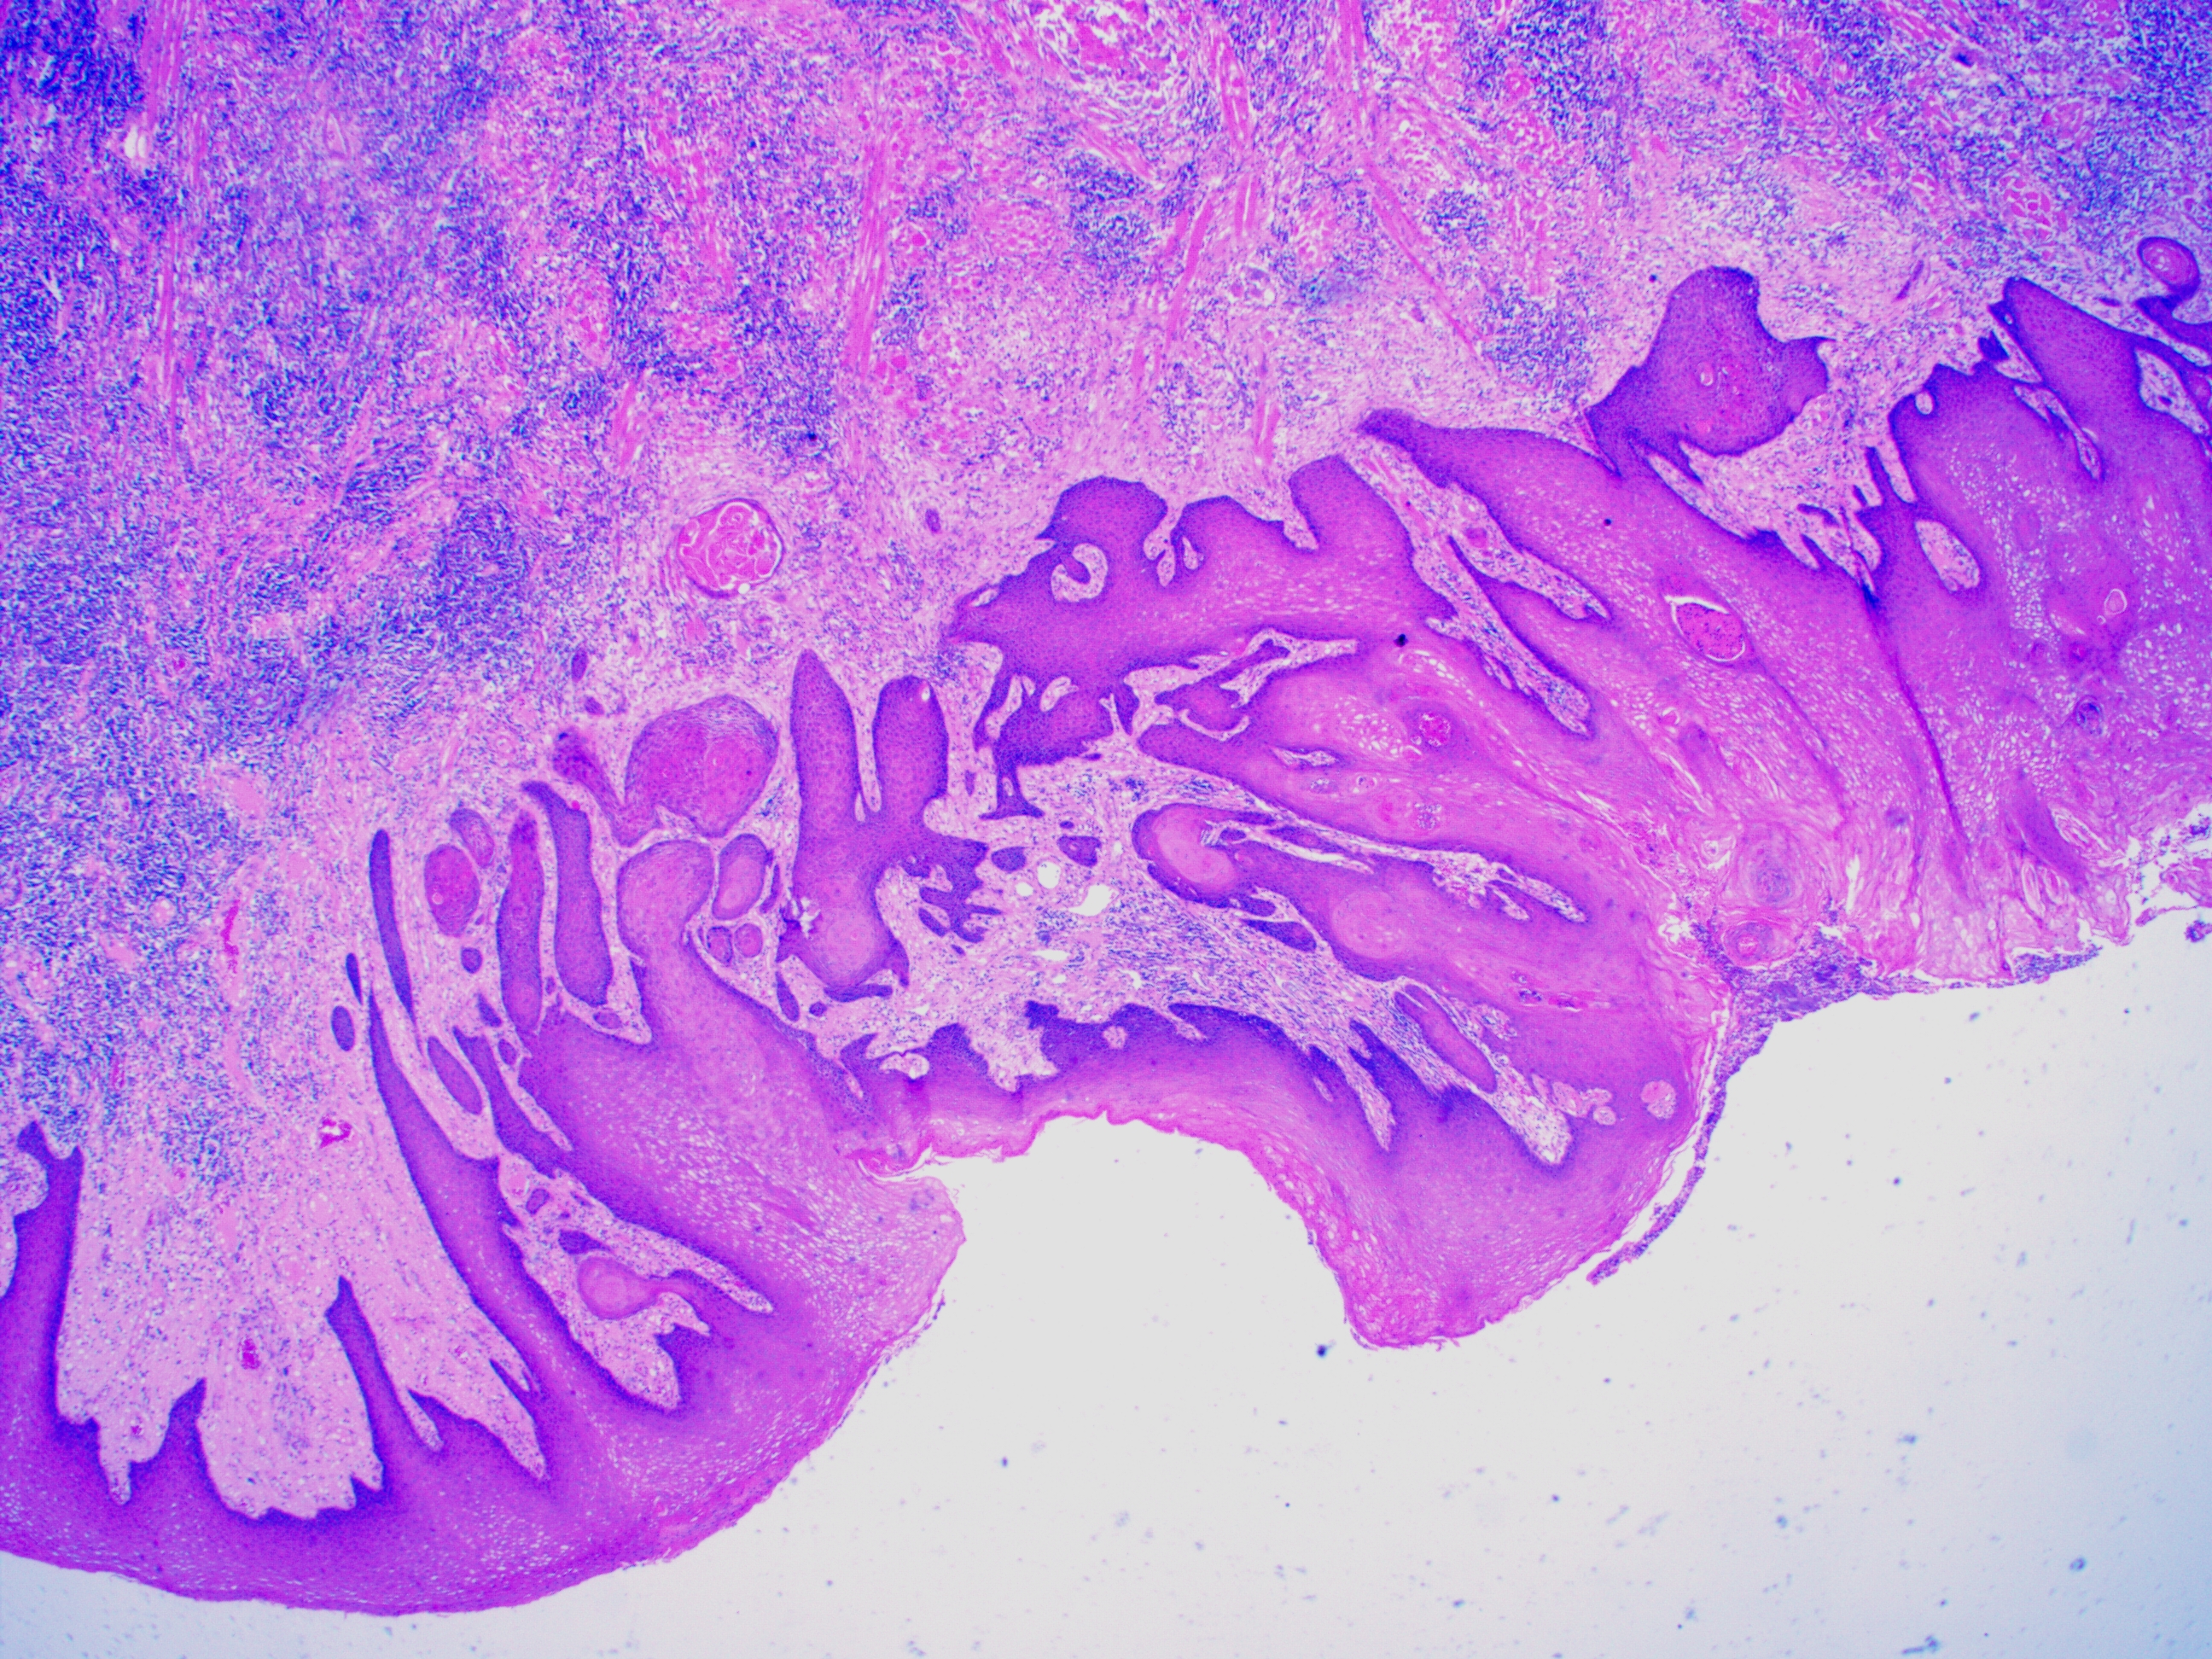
Above: original magnification x20.
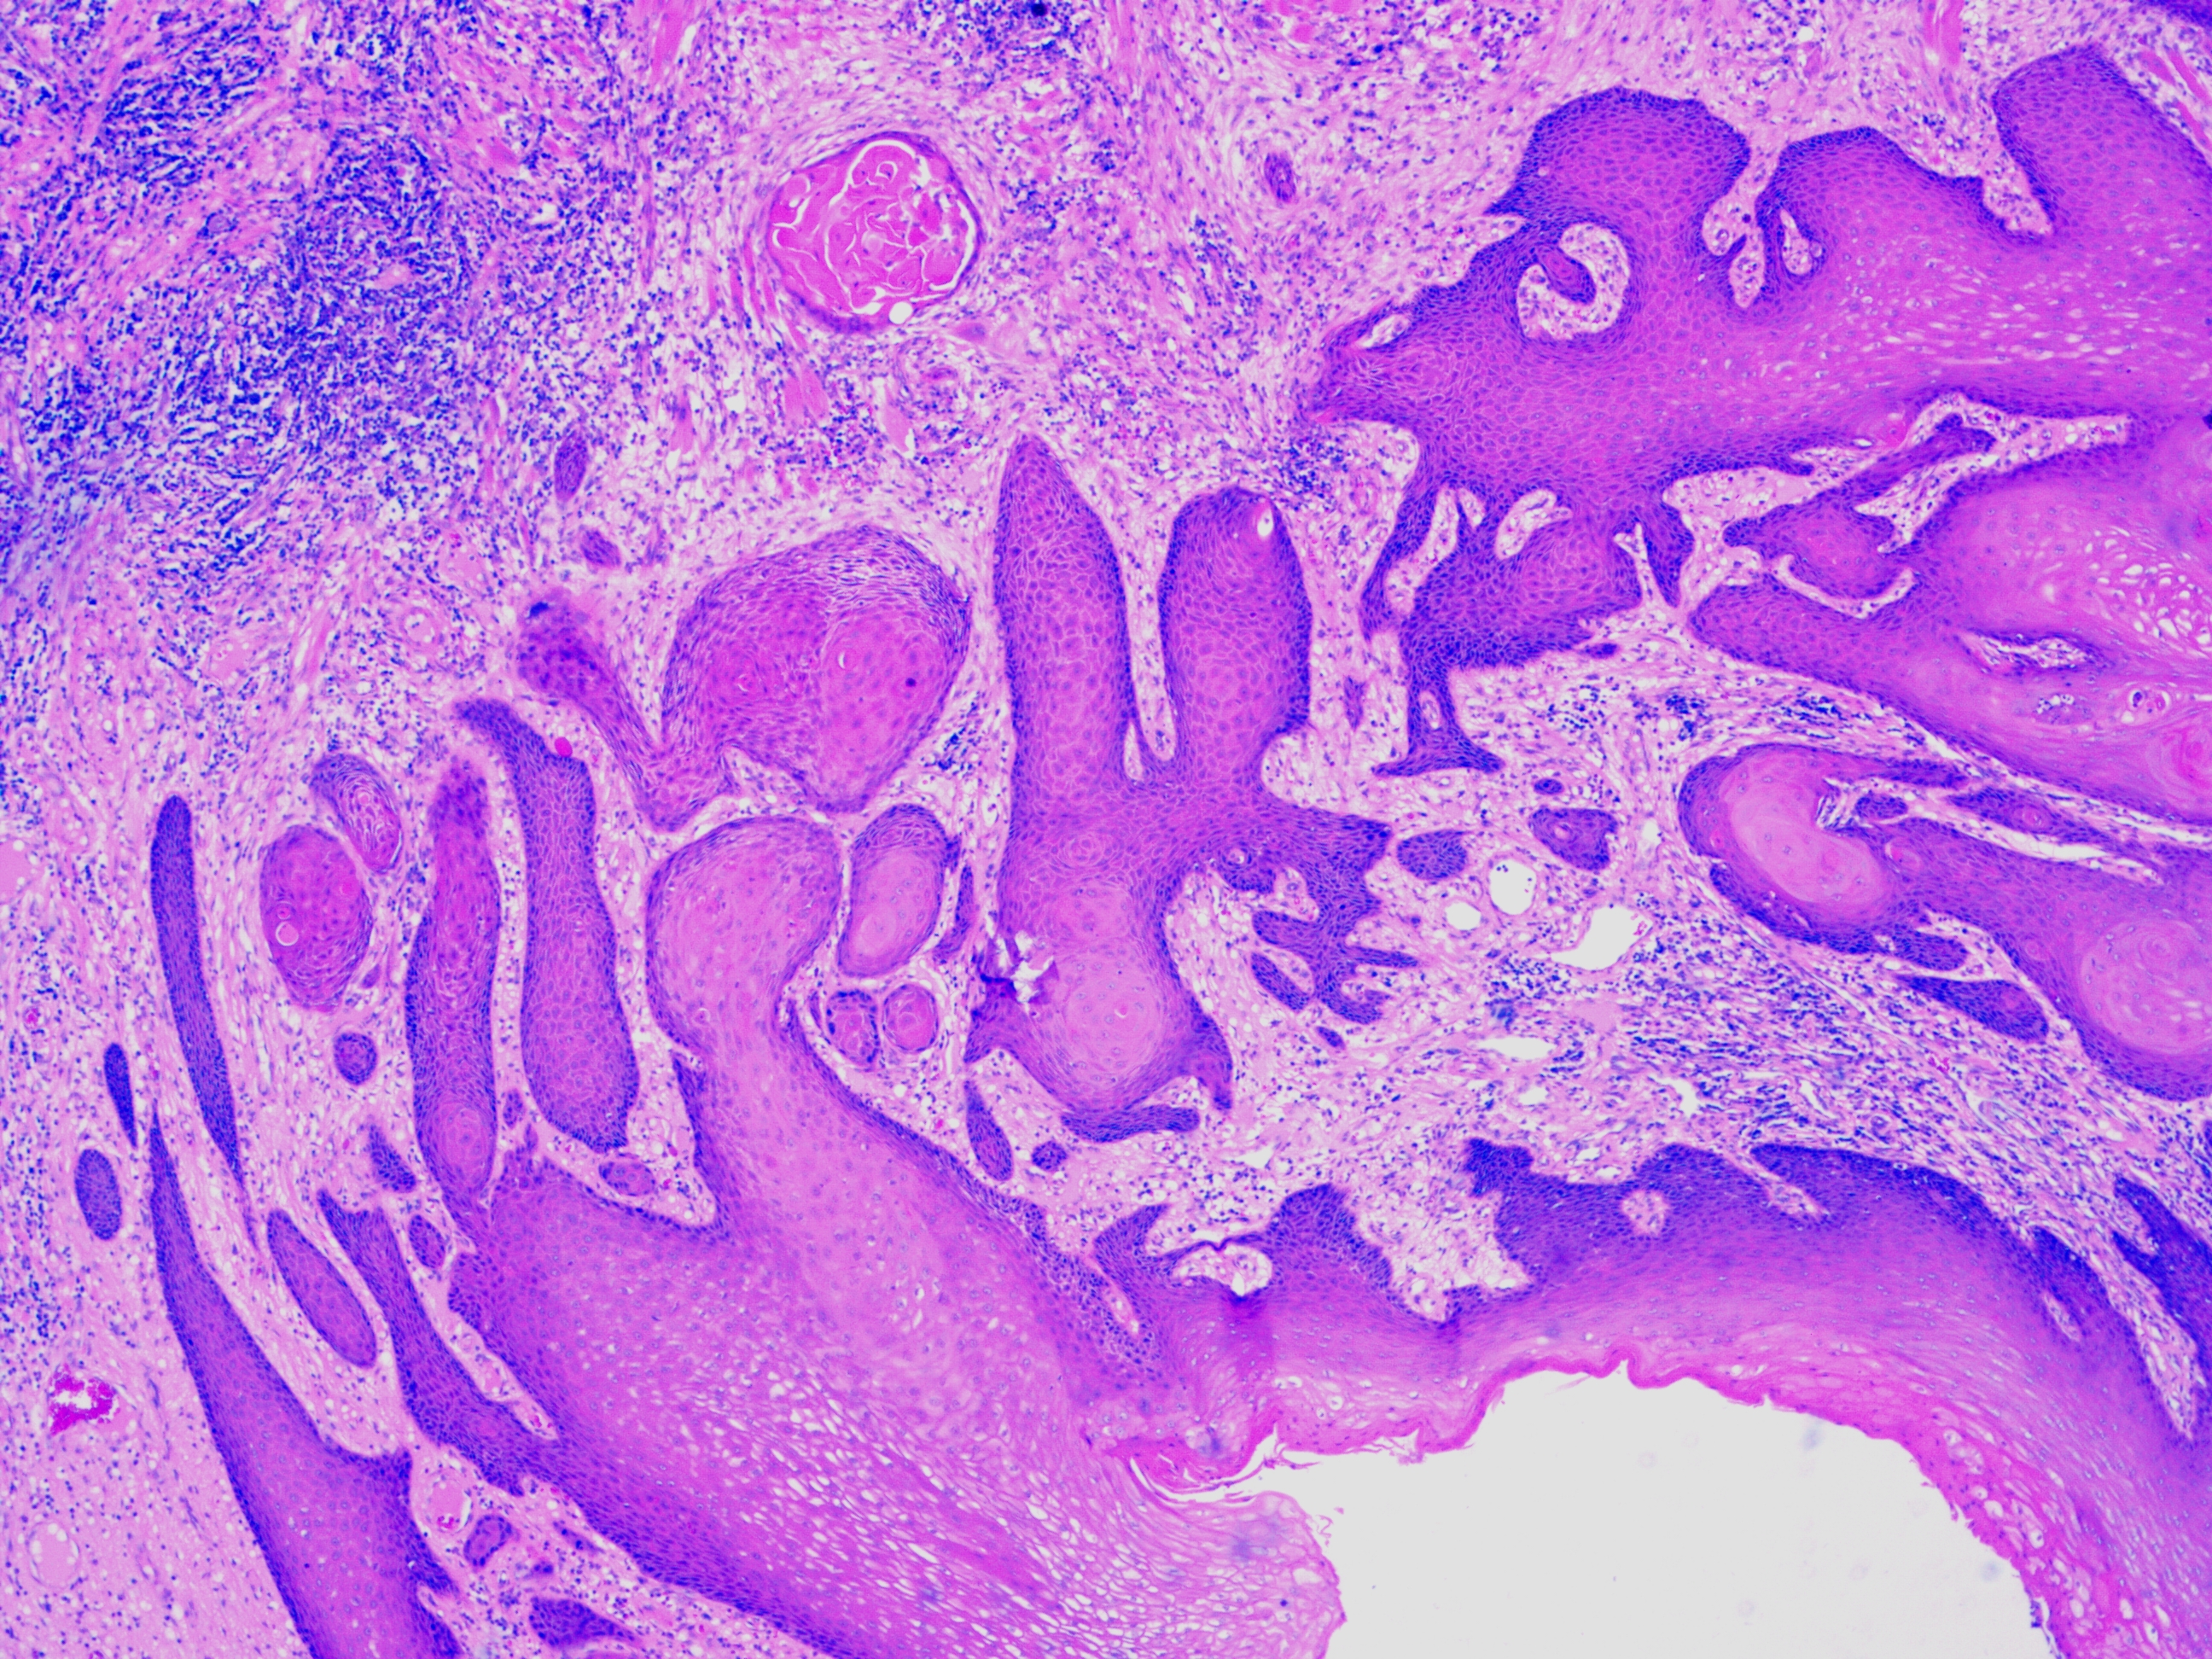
Above: original magnification x40.
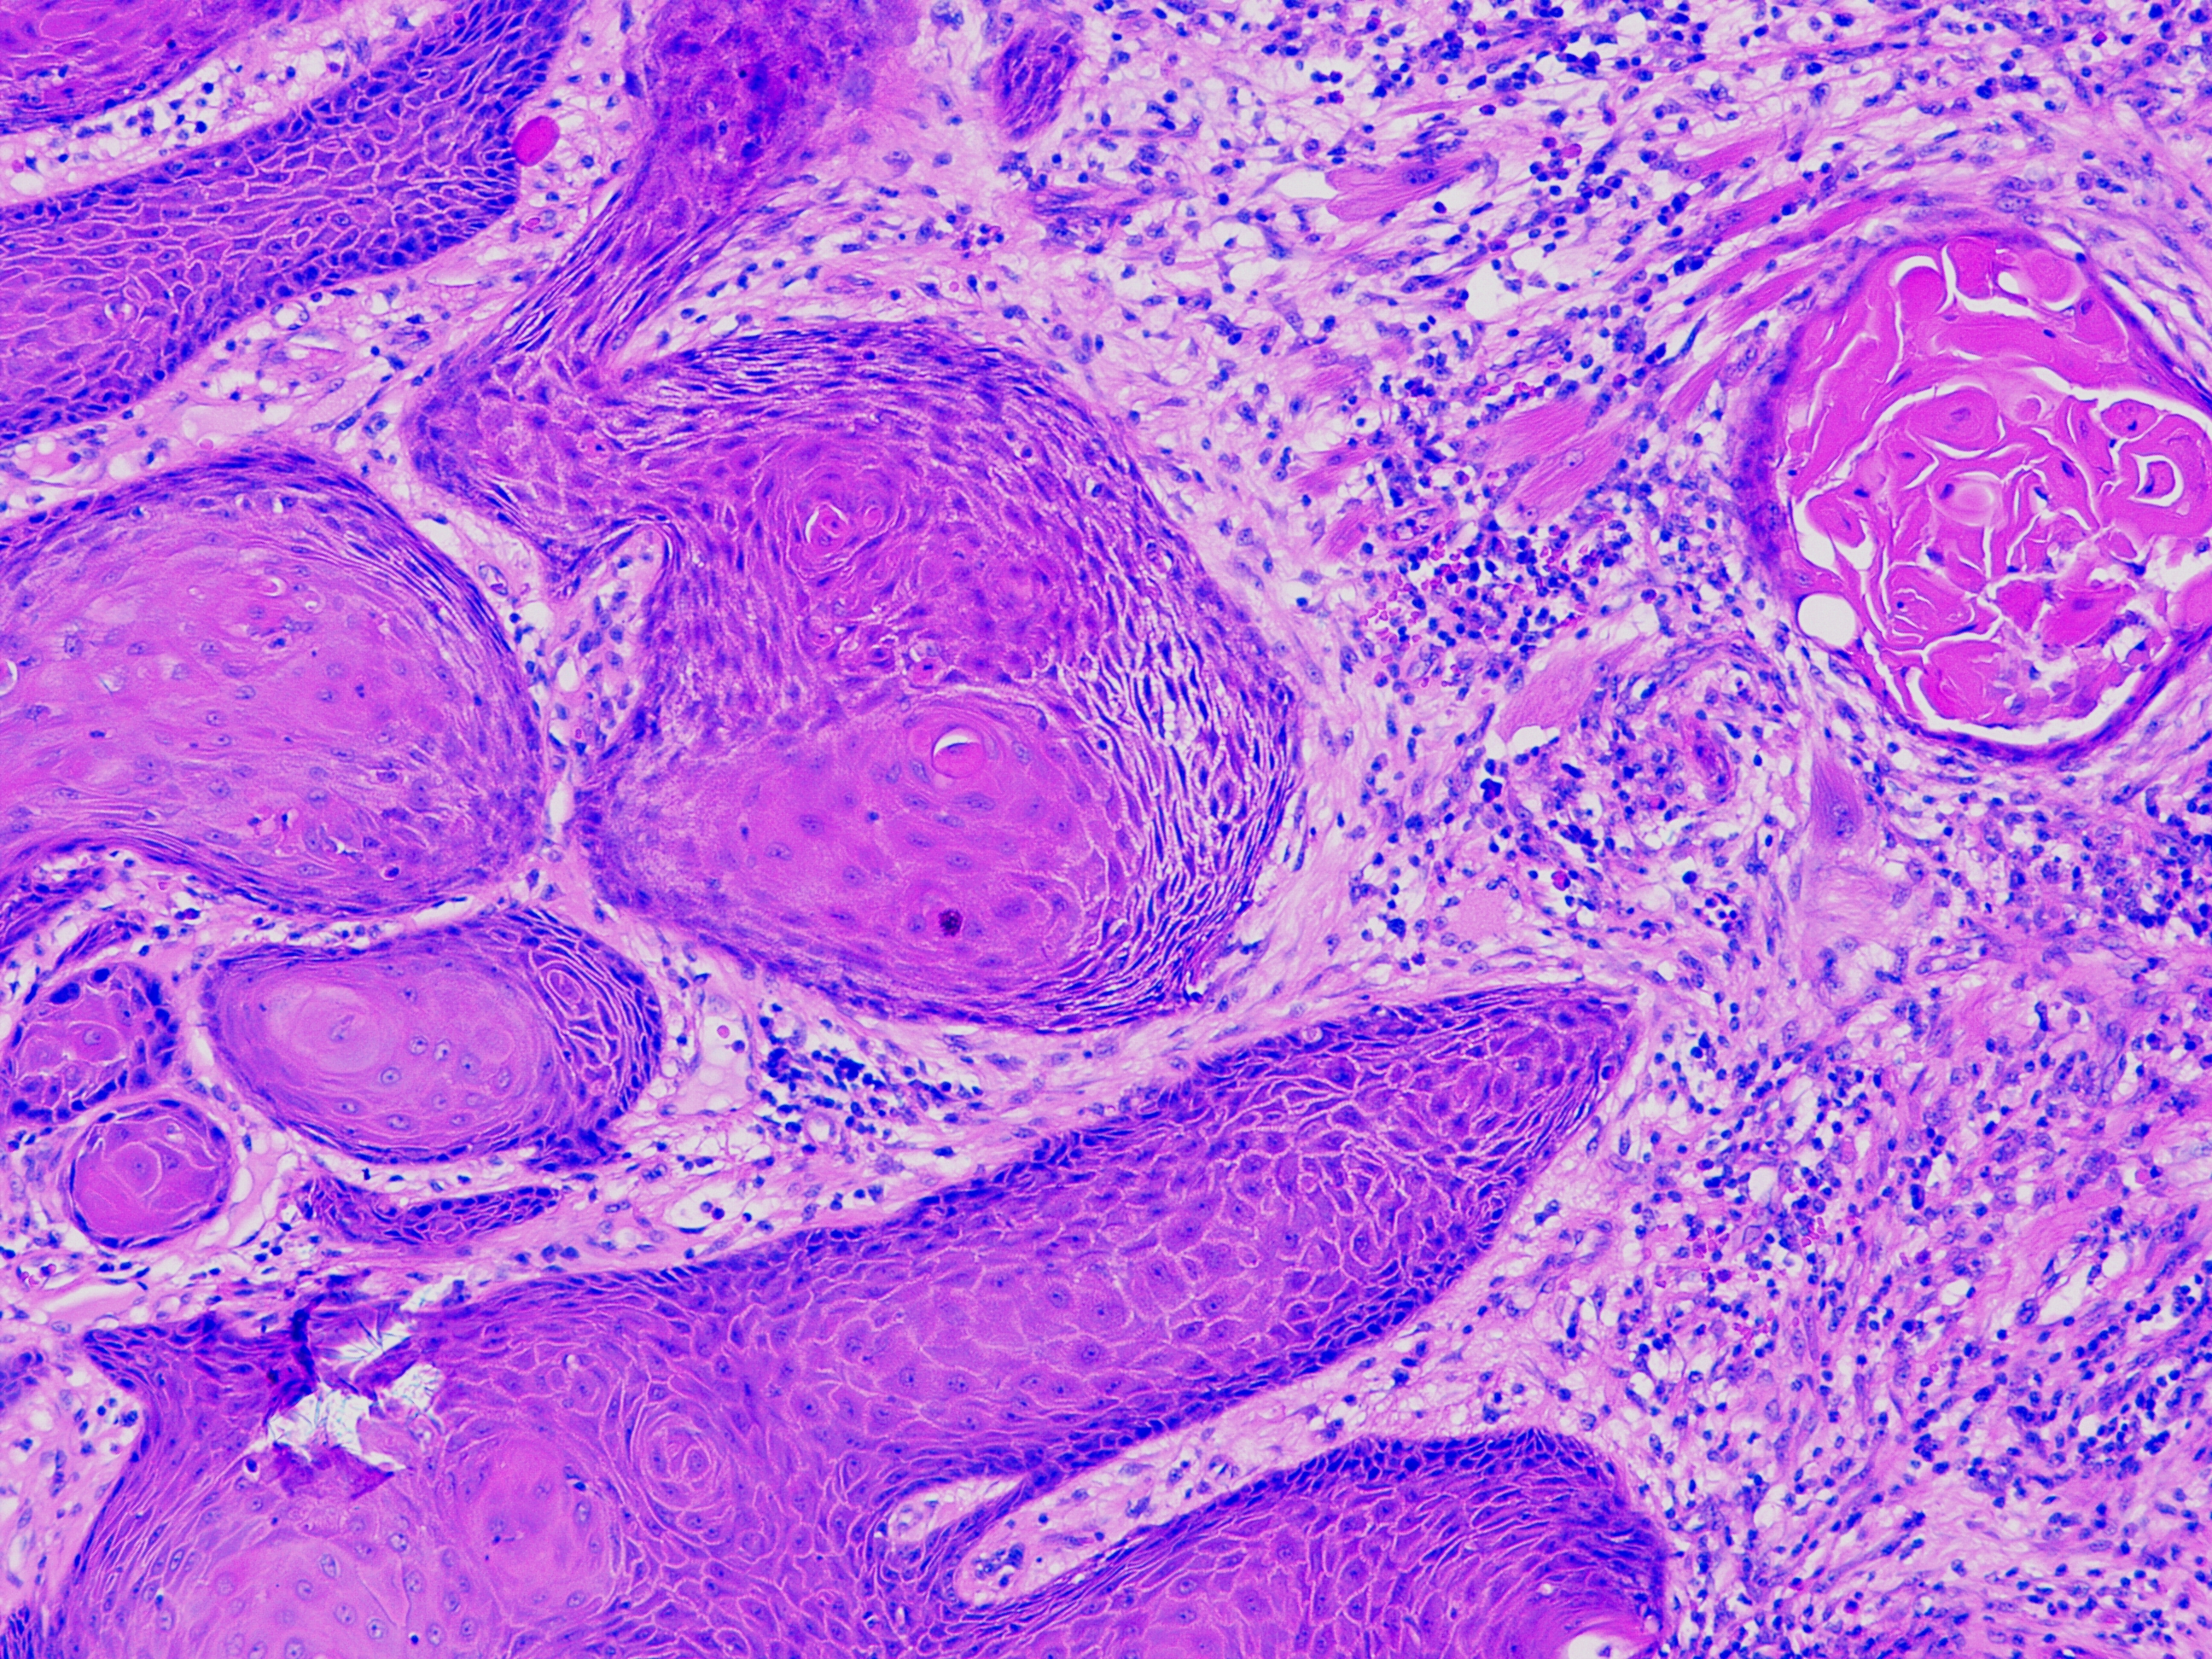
Above: original magnification x100.
Formalin-fixed, paraffin-embedded tissue from the tongue, stained with H&E; three views of one area from the tumor core.
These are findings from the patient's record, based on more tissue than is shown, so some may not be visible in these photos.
{
  "diagnosis": "squamous cell carcinoma",
  "differentiation": "well differentiated",
  "recorded_in_chart": {
    "perineural_invasion": false,
    "vascular_invasion": false,
    "lymph_node_metastasis": false,
    "resection_margin": "negative"
  }
}